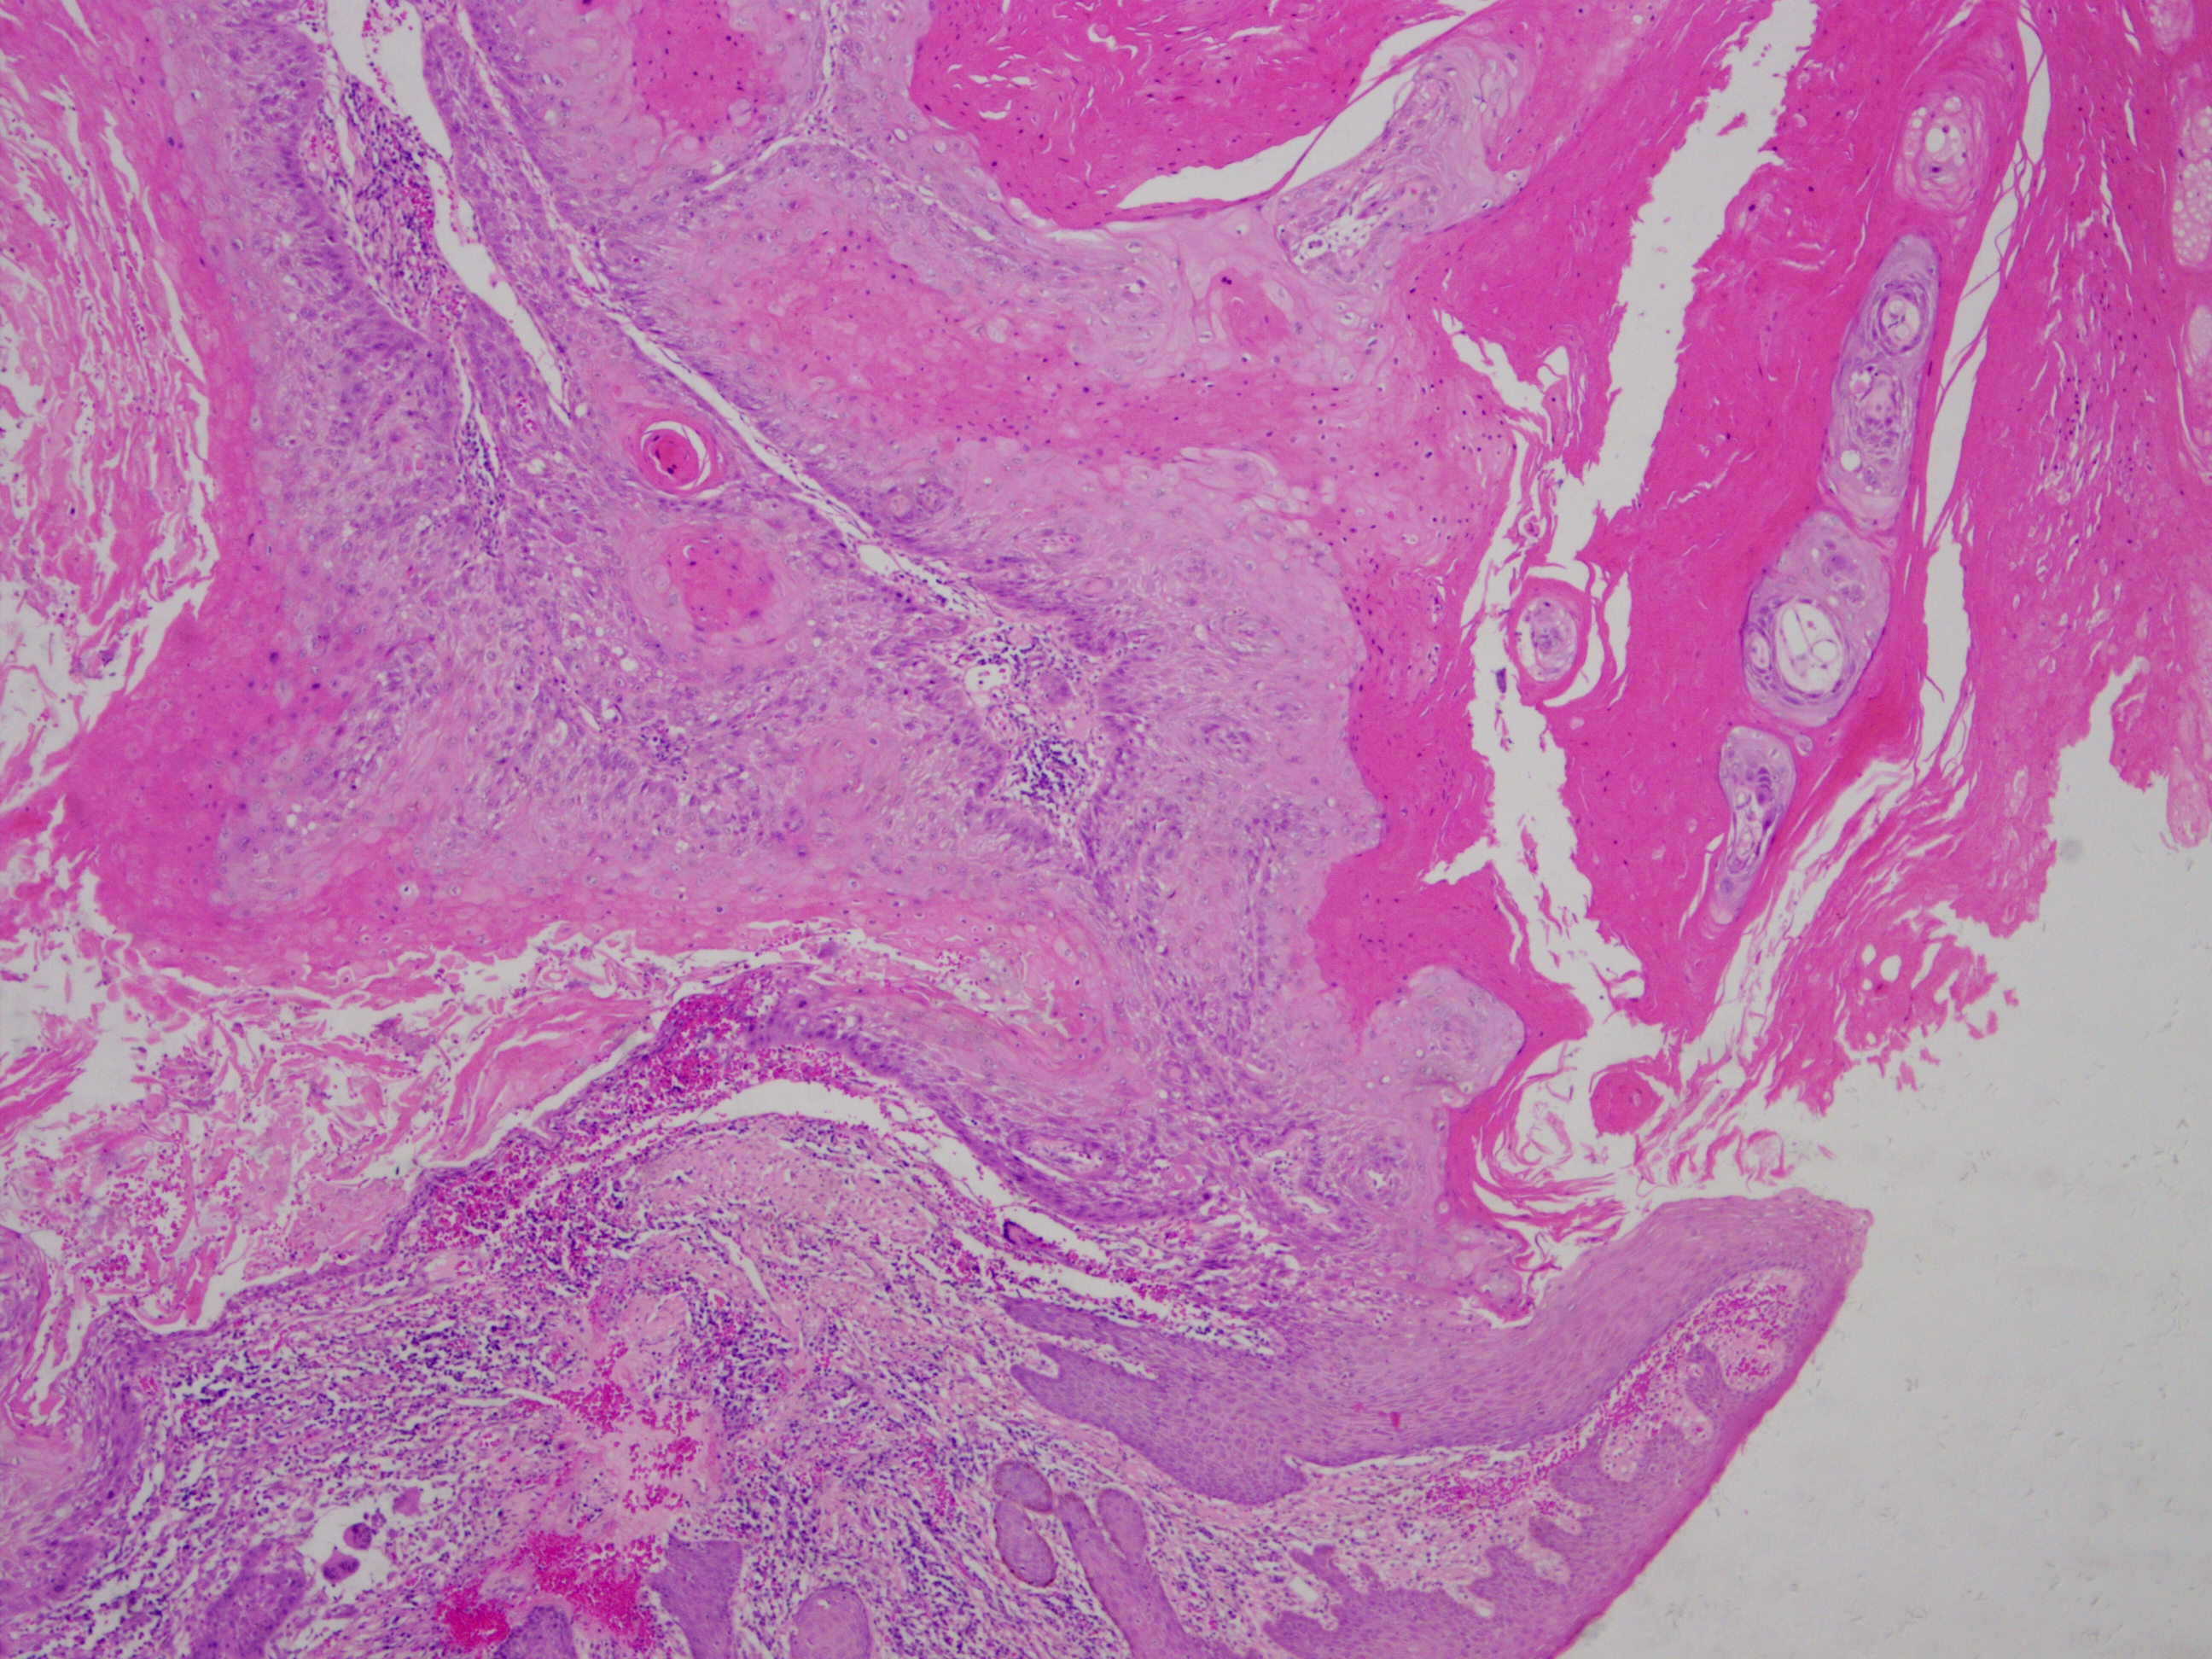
(H&E, total magnification 40×)
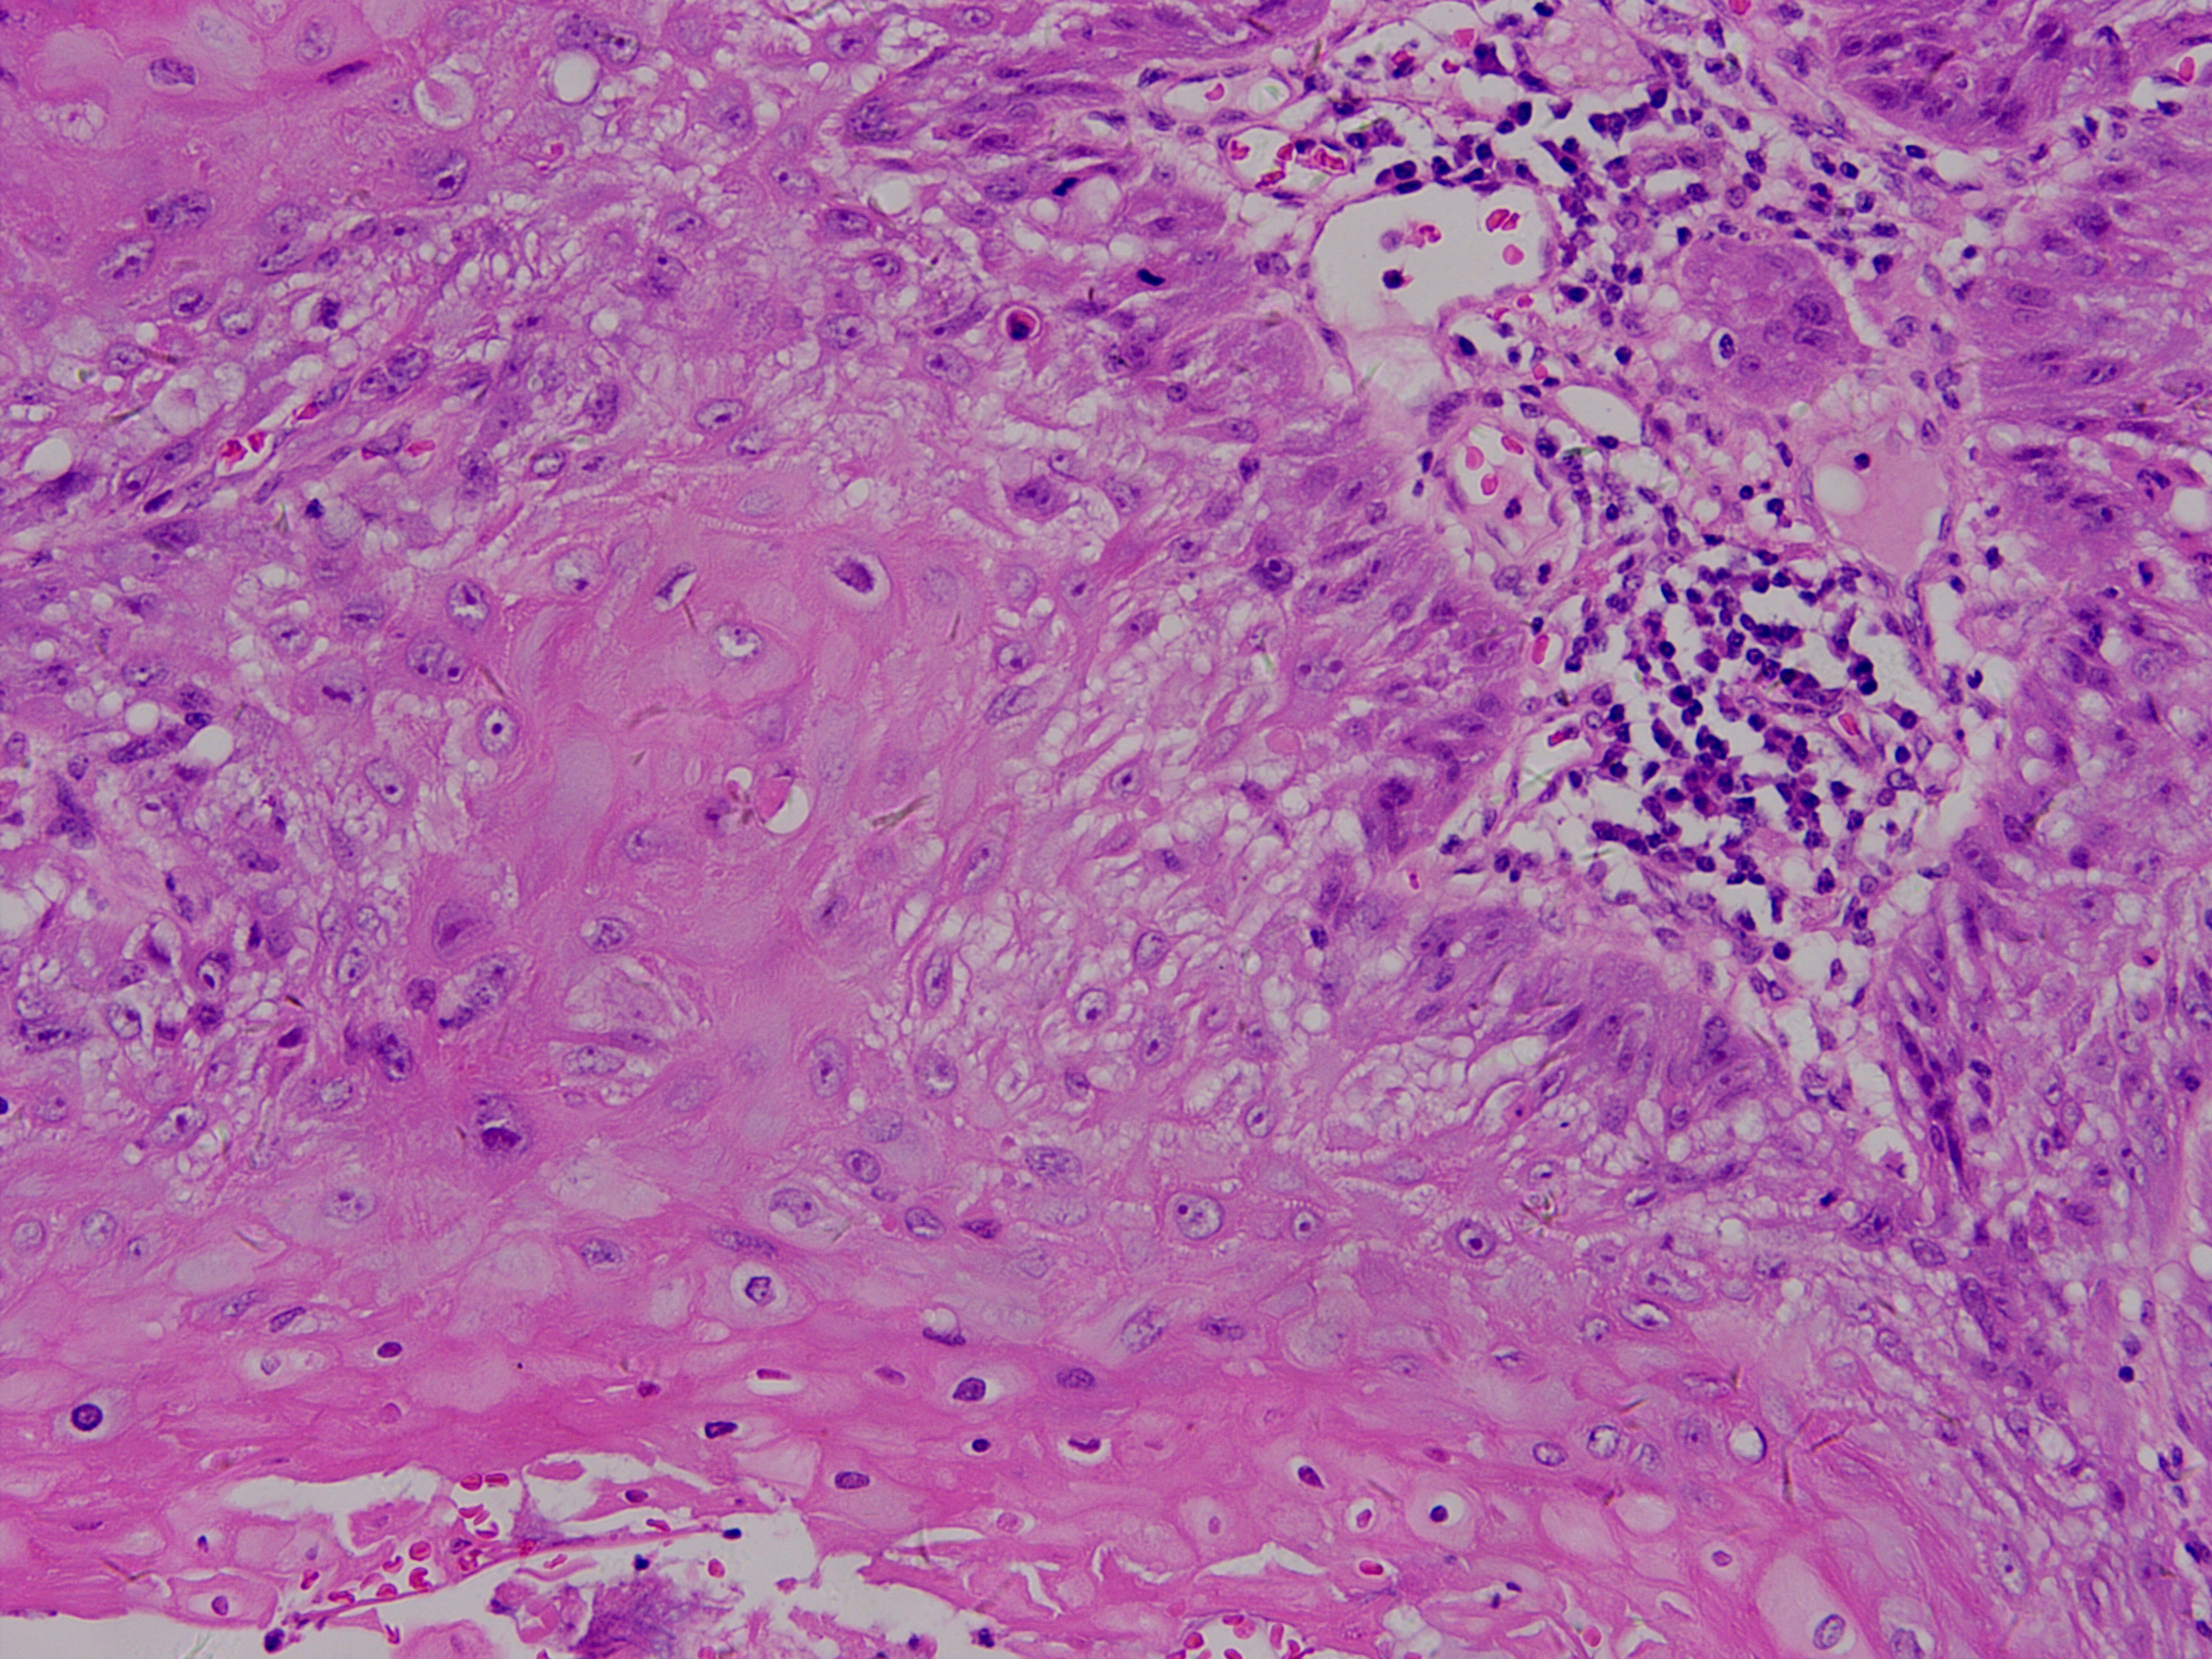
(H&E, total magnification 200×)
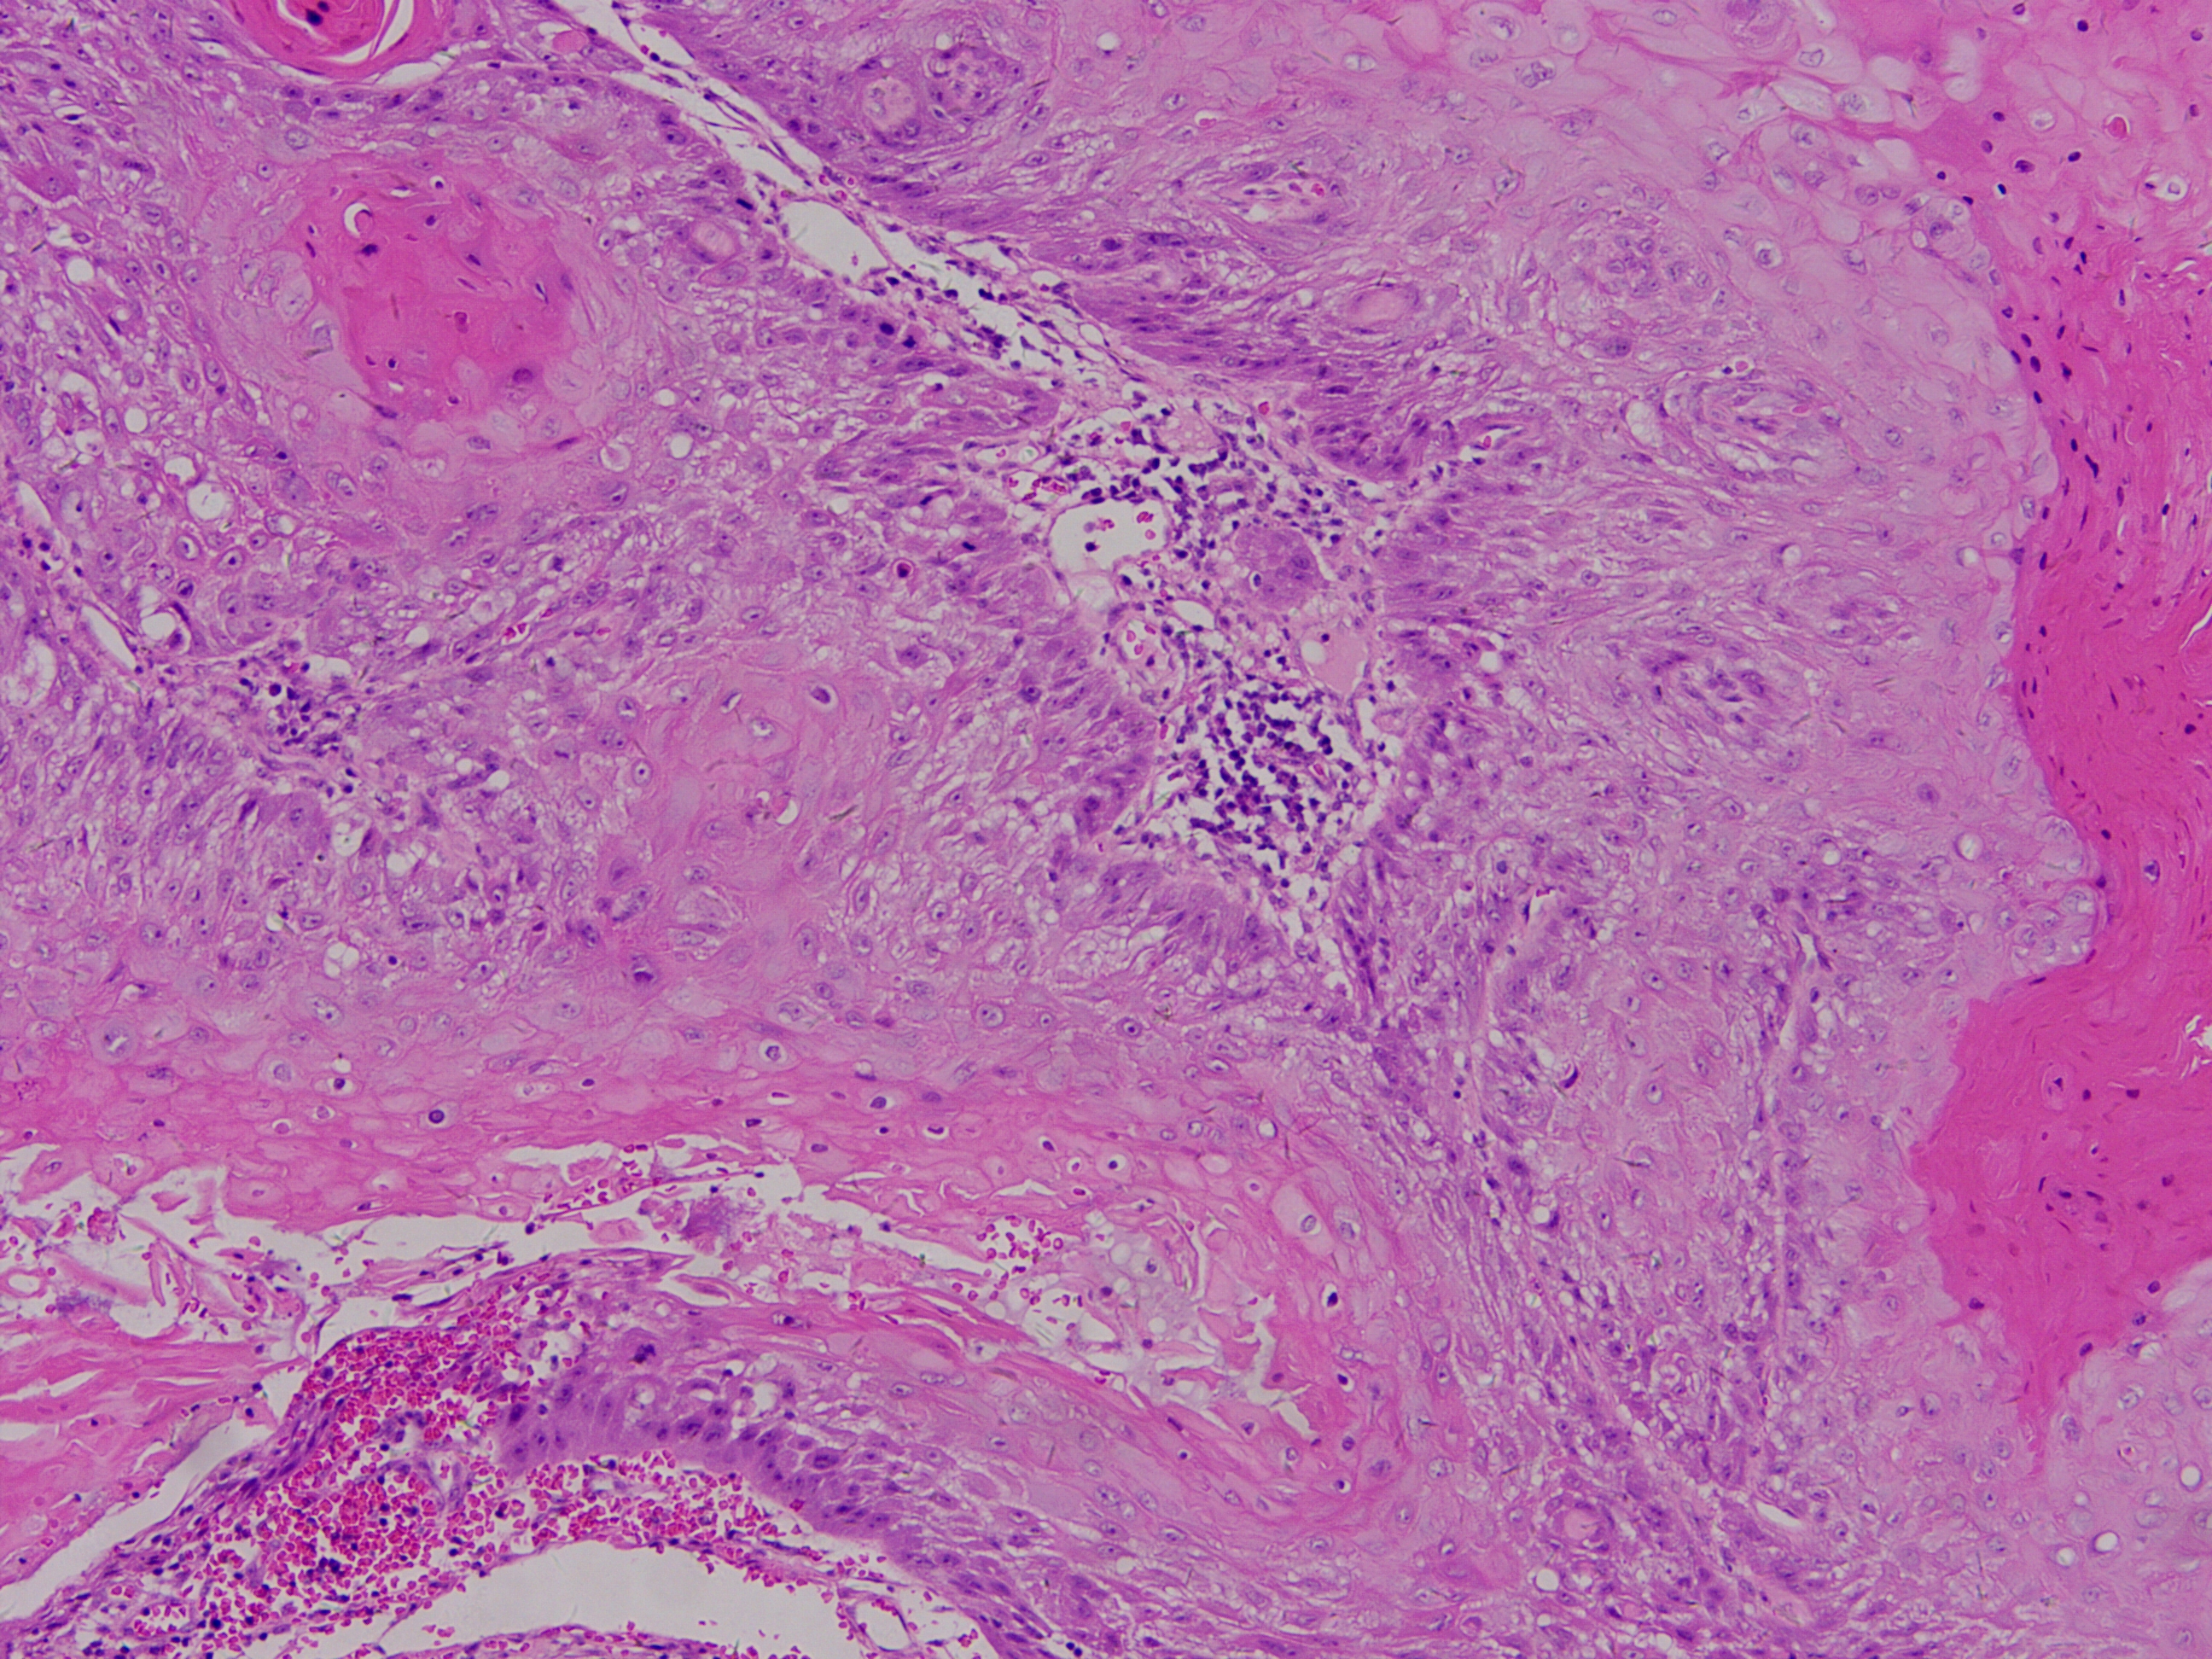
(H&E, total magnification 100×)
Histology of a lesion of the gingiva or jaw (H&E). The pathologist photographed the tumor.
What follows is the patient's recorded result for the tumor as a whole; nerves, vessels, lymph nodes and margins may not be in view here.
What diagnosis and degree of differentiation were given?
Squamous cell carcinoma, moderately differentiated.
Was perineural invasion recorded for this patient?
No.
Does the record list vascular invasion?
No, none was recorded.
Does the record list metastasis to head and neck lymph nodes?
No.
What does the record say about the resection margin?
Negative.